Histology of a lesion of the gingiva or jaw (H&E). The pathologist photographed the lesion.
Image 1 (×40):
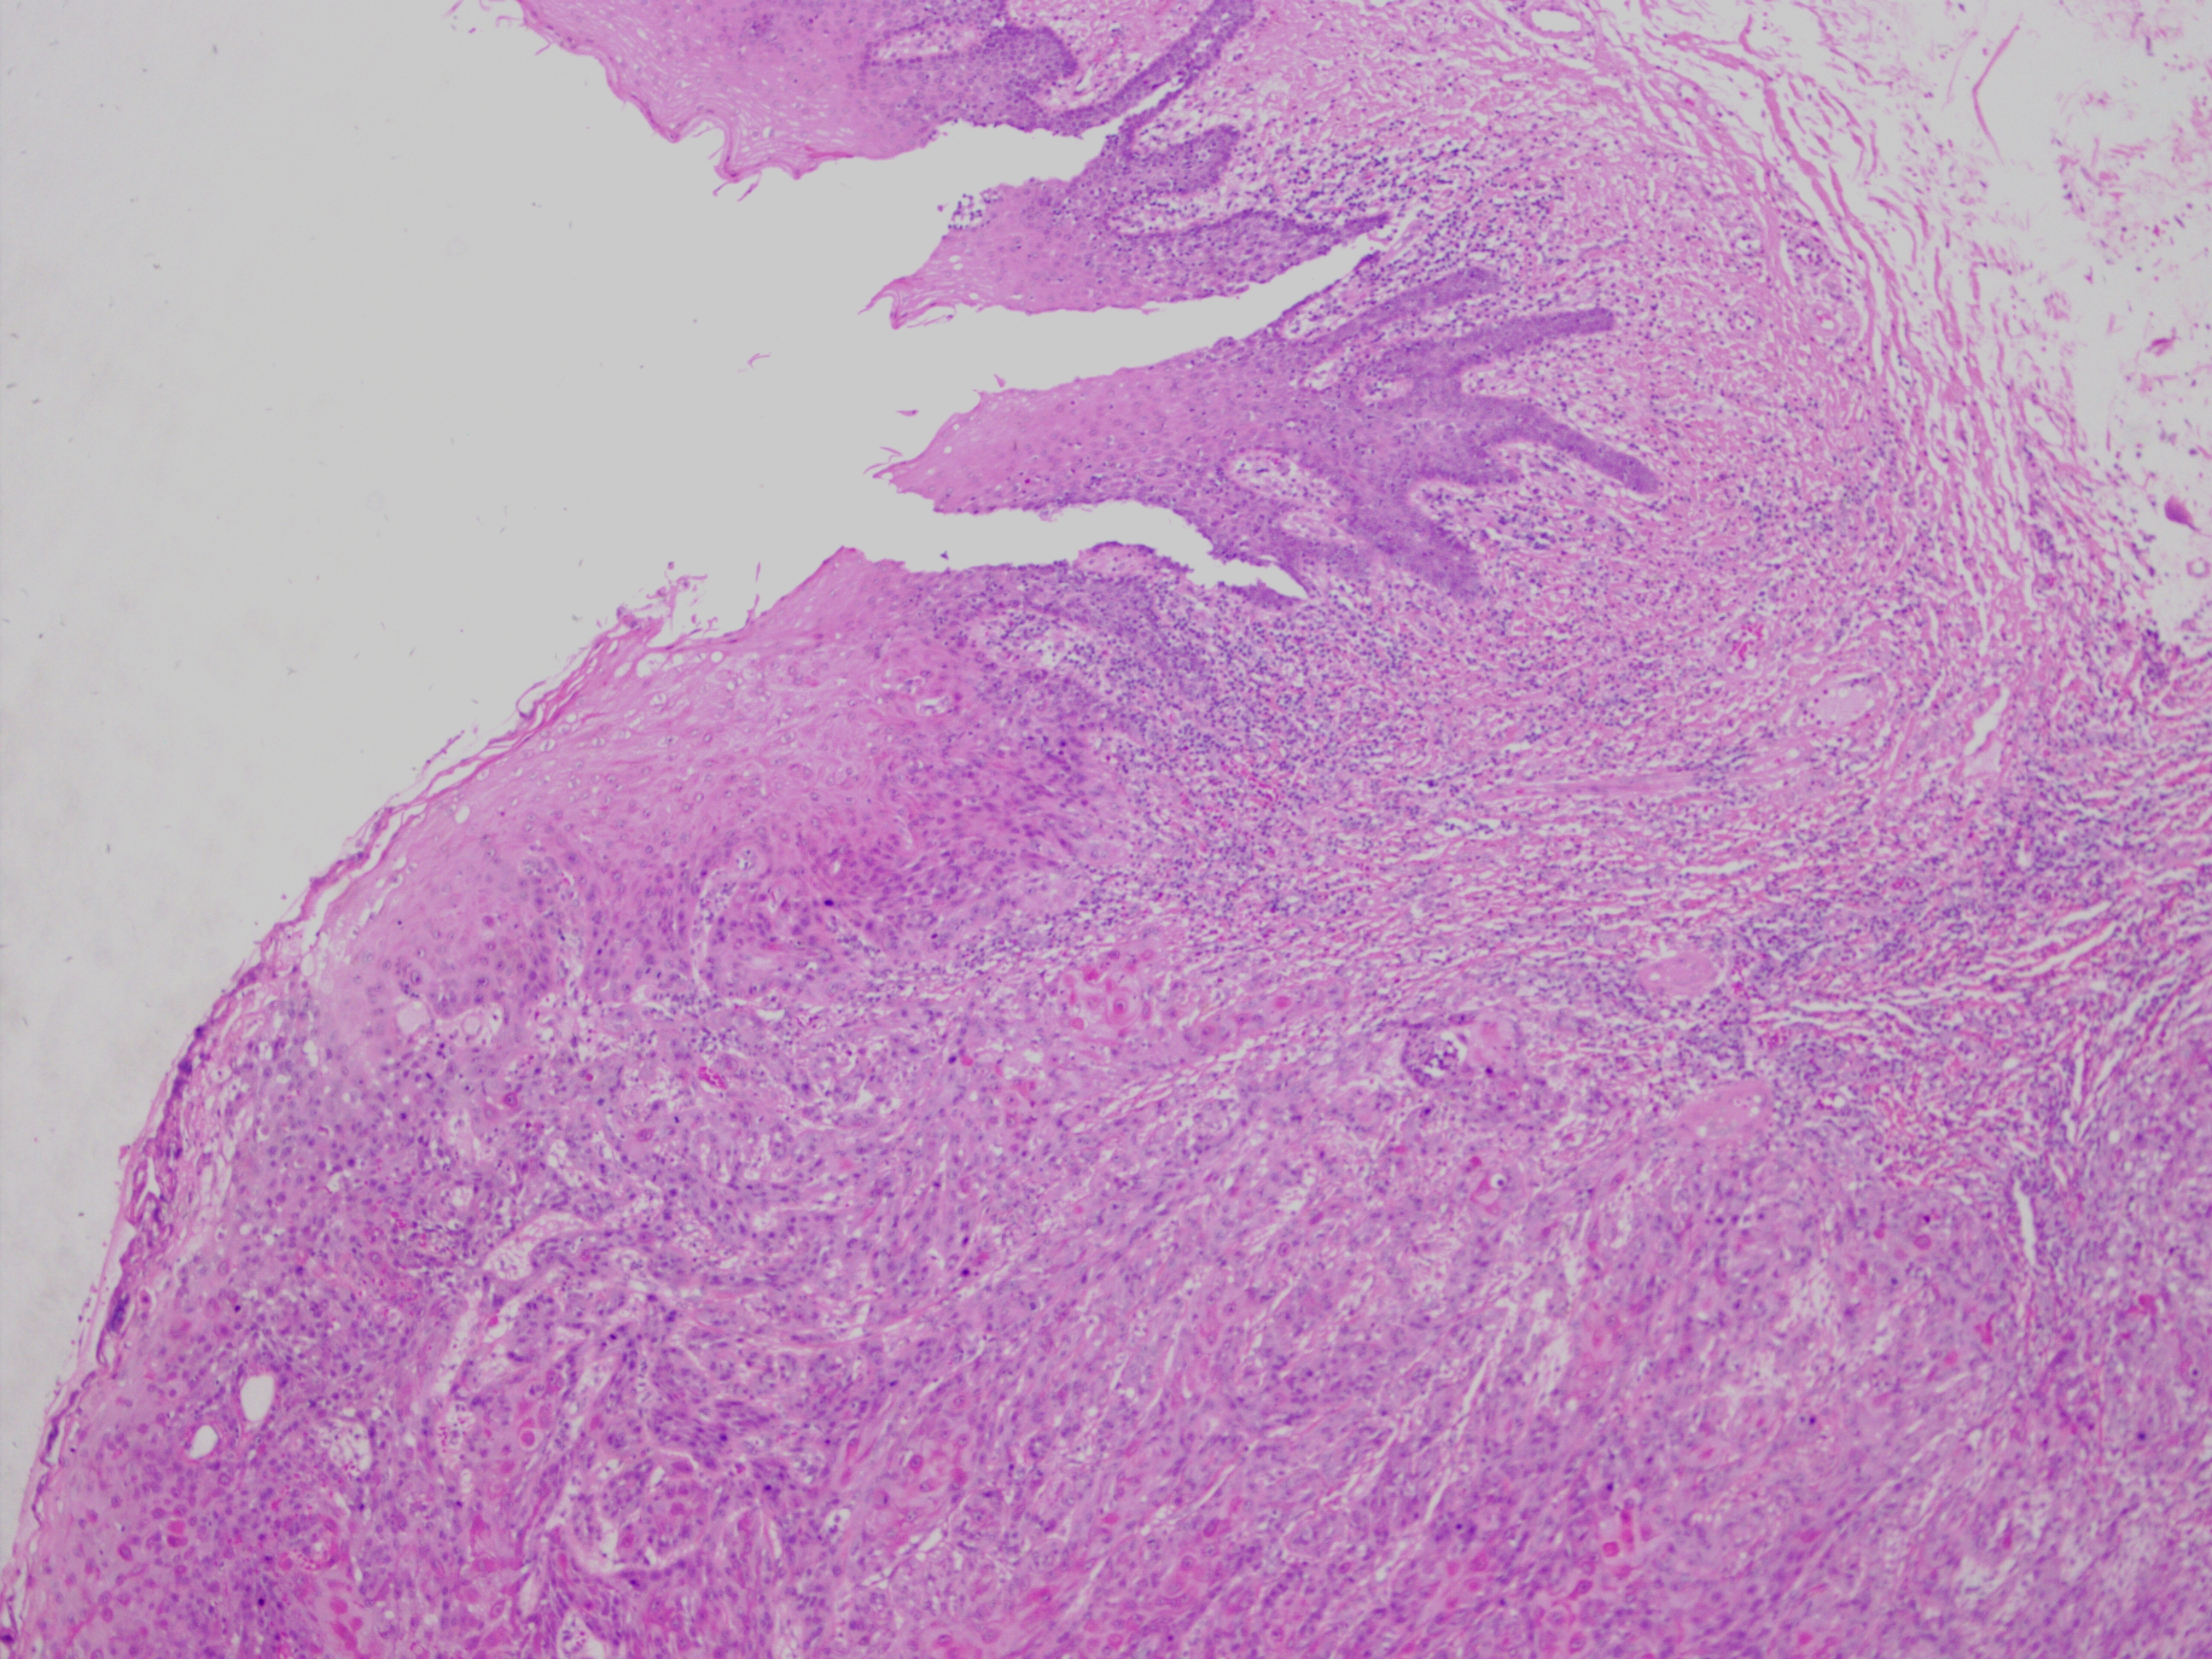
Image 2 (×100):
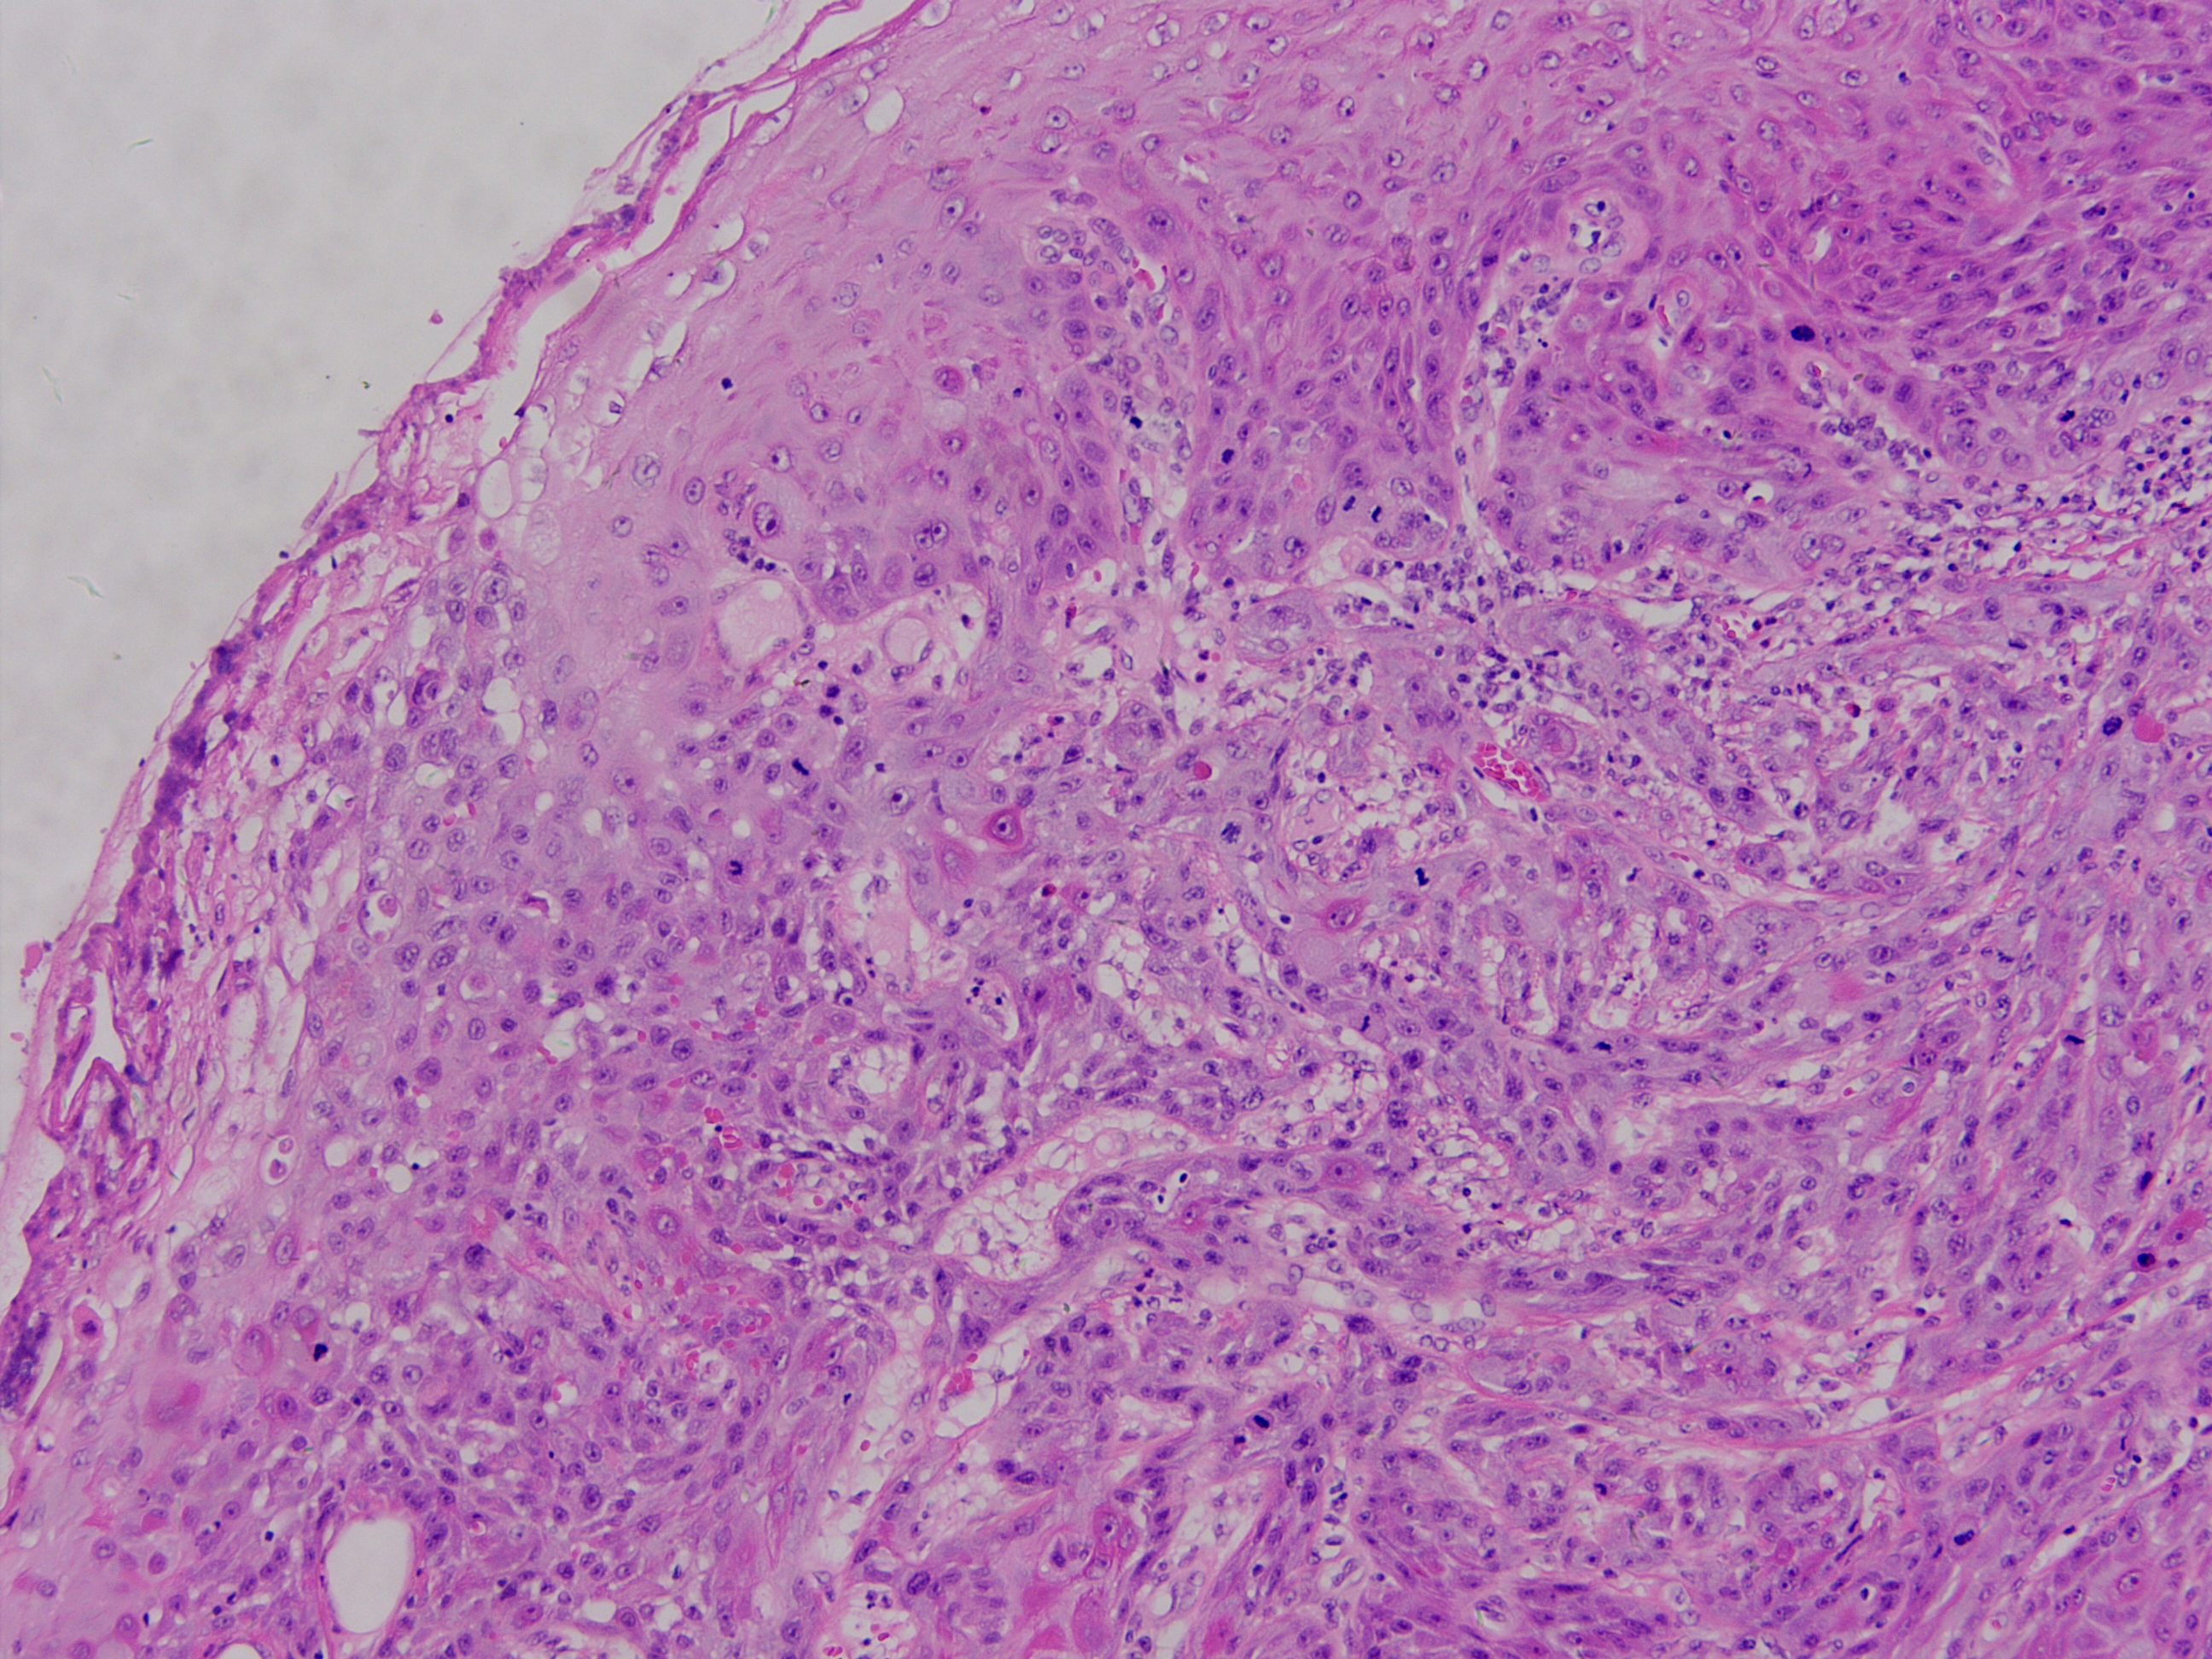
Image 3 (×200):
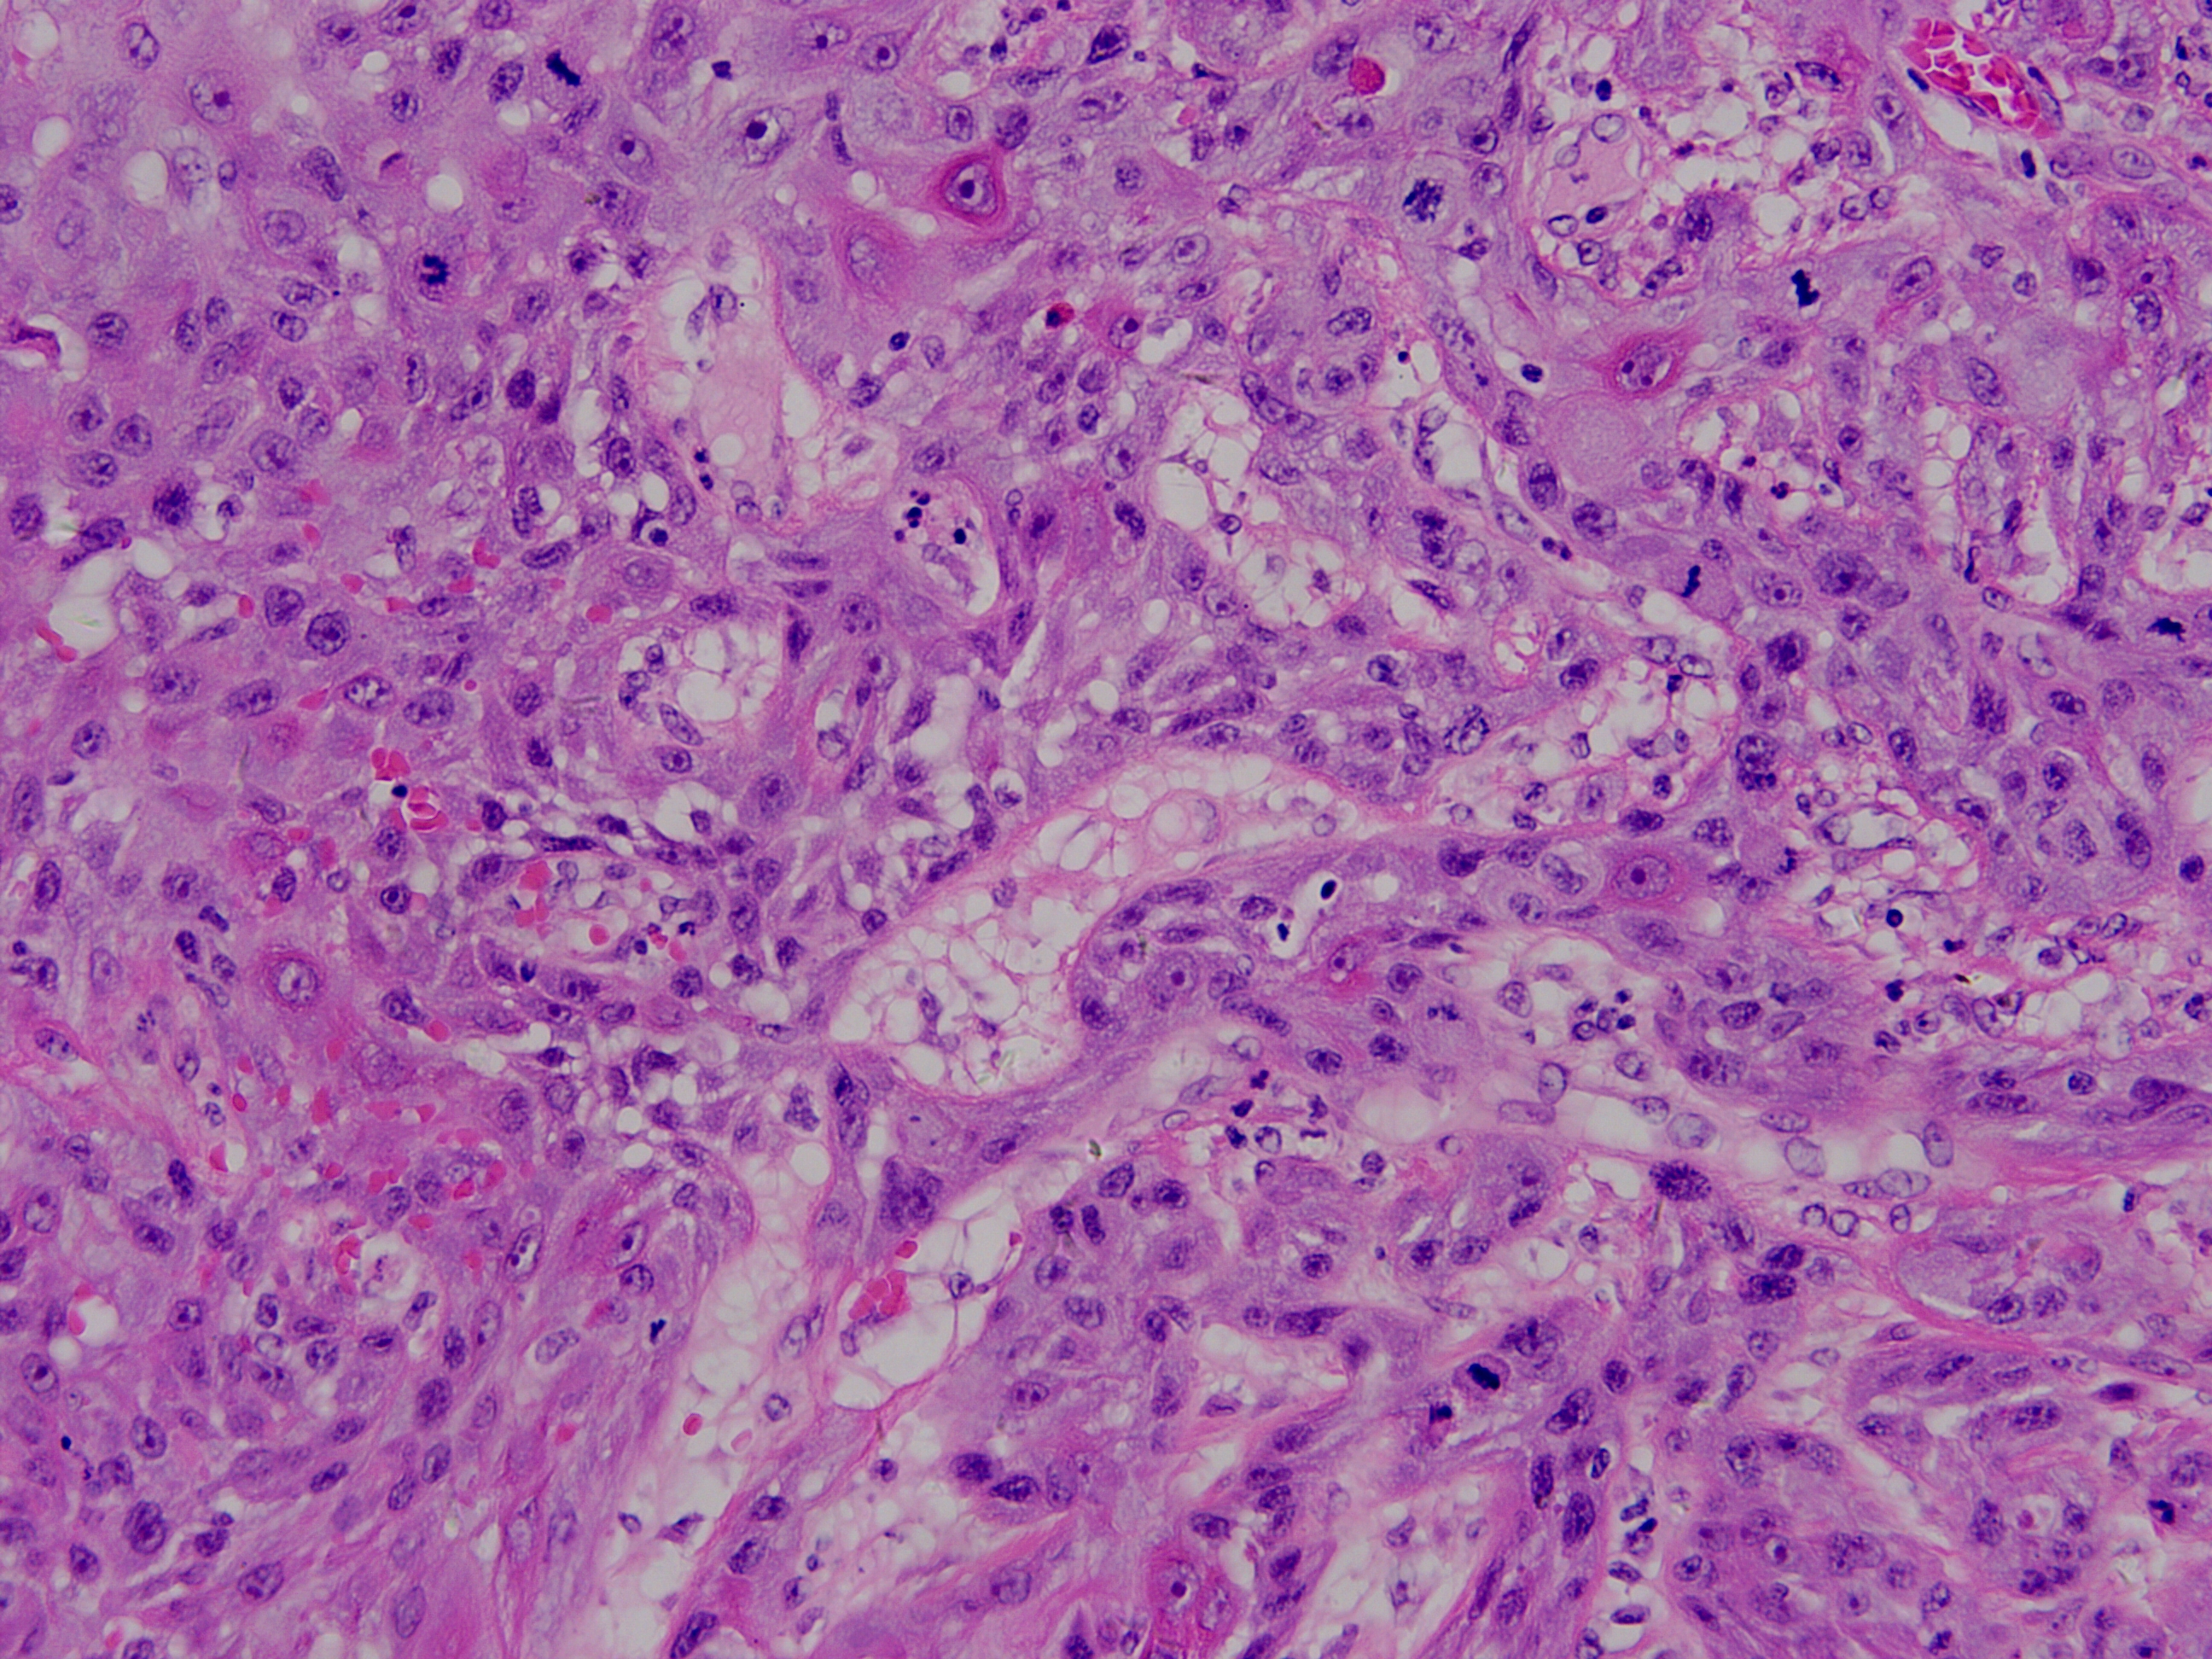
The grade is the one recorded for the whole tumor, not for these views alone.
The tumor was diagnosed as moderately differentiated oral squamous cell carcinoma.